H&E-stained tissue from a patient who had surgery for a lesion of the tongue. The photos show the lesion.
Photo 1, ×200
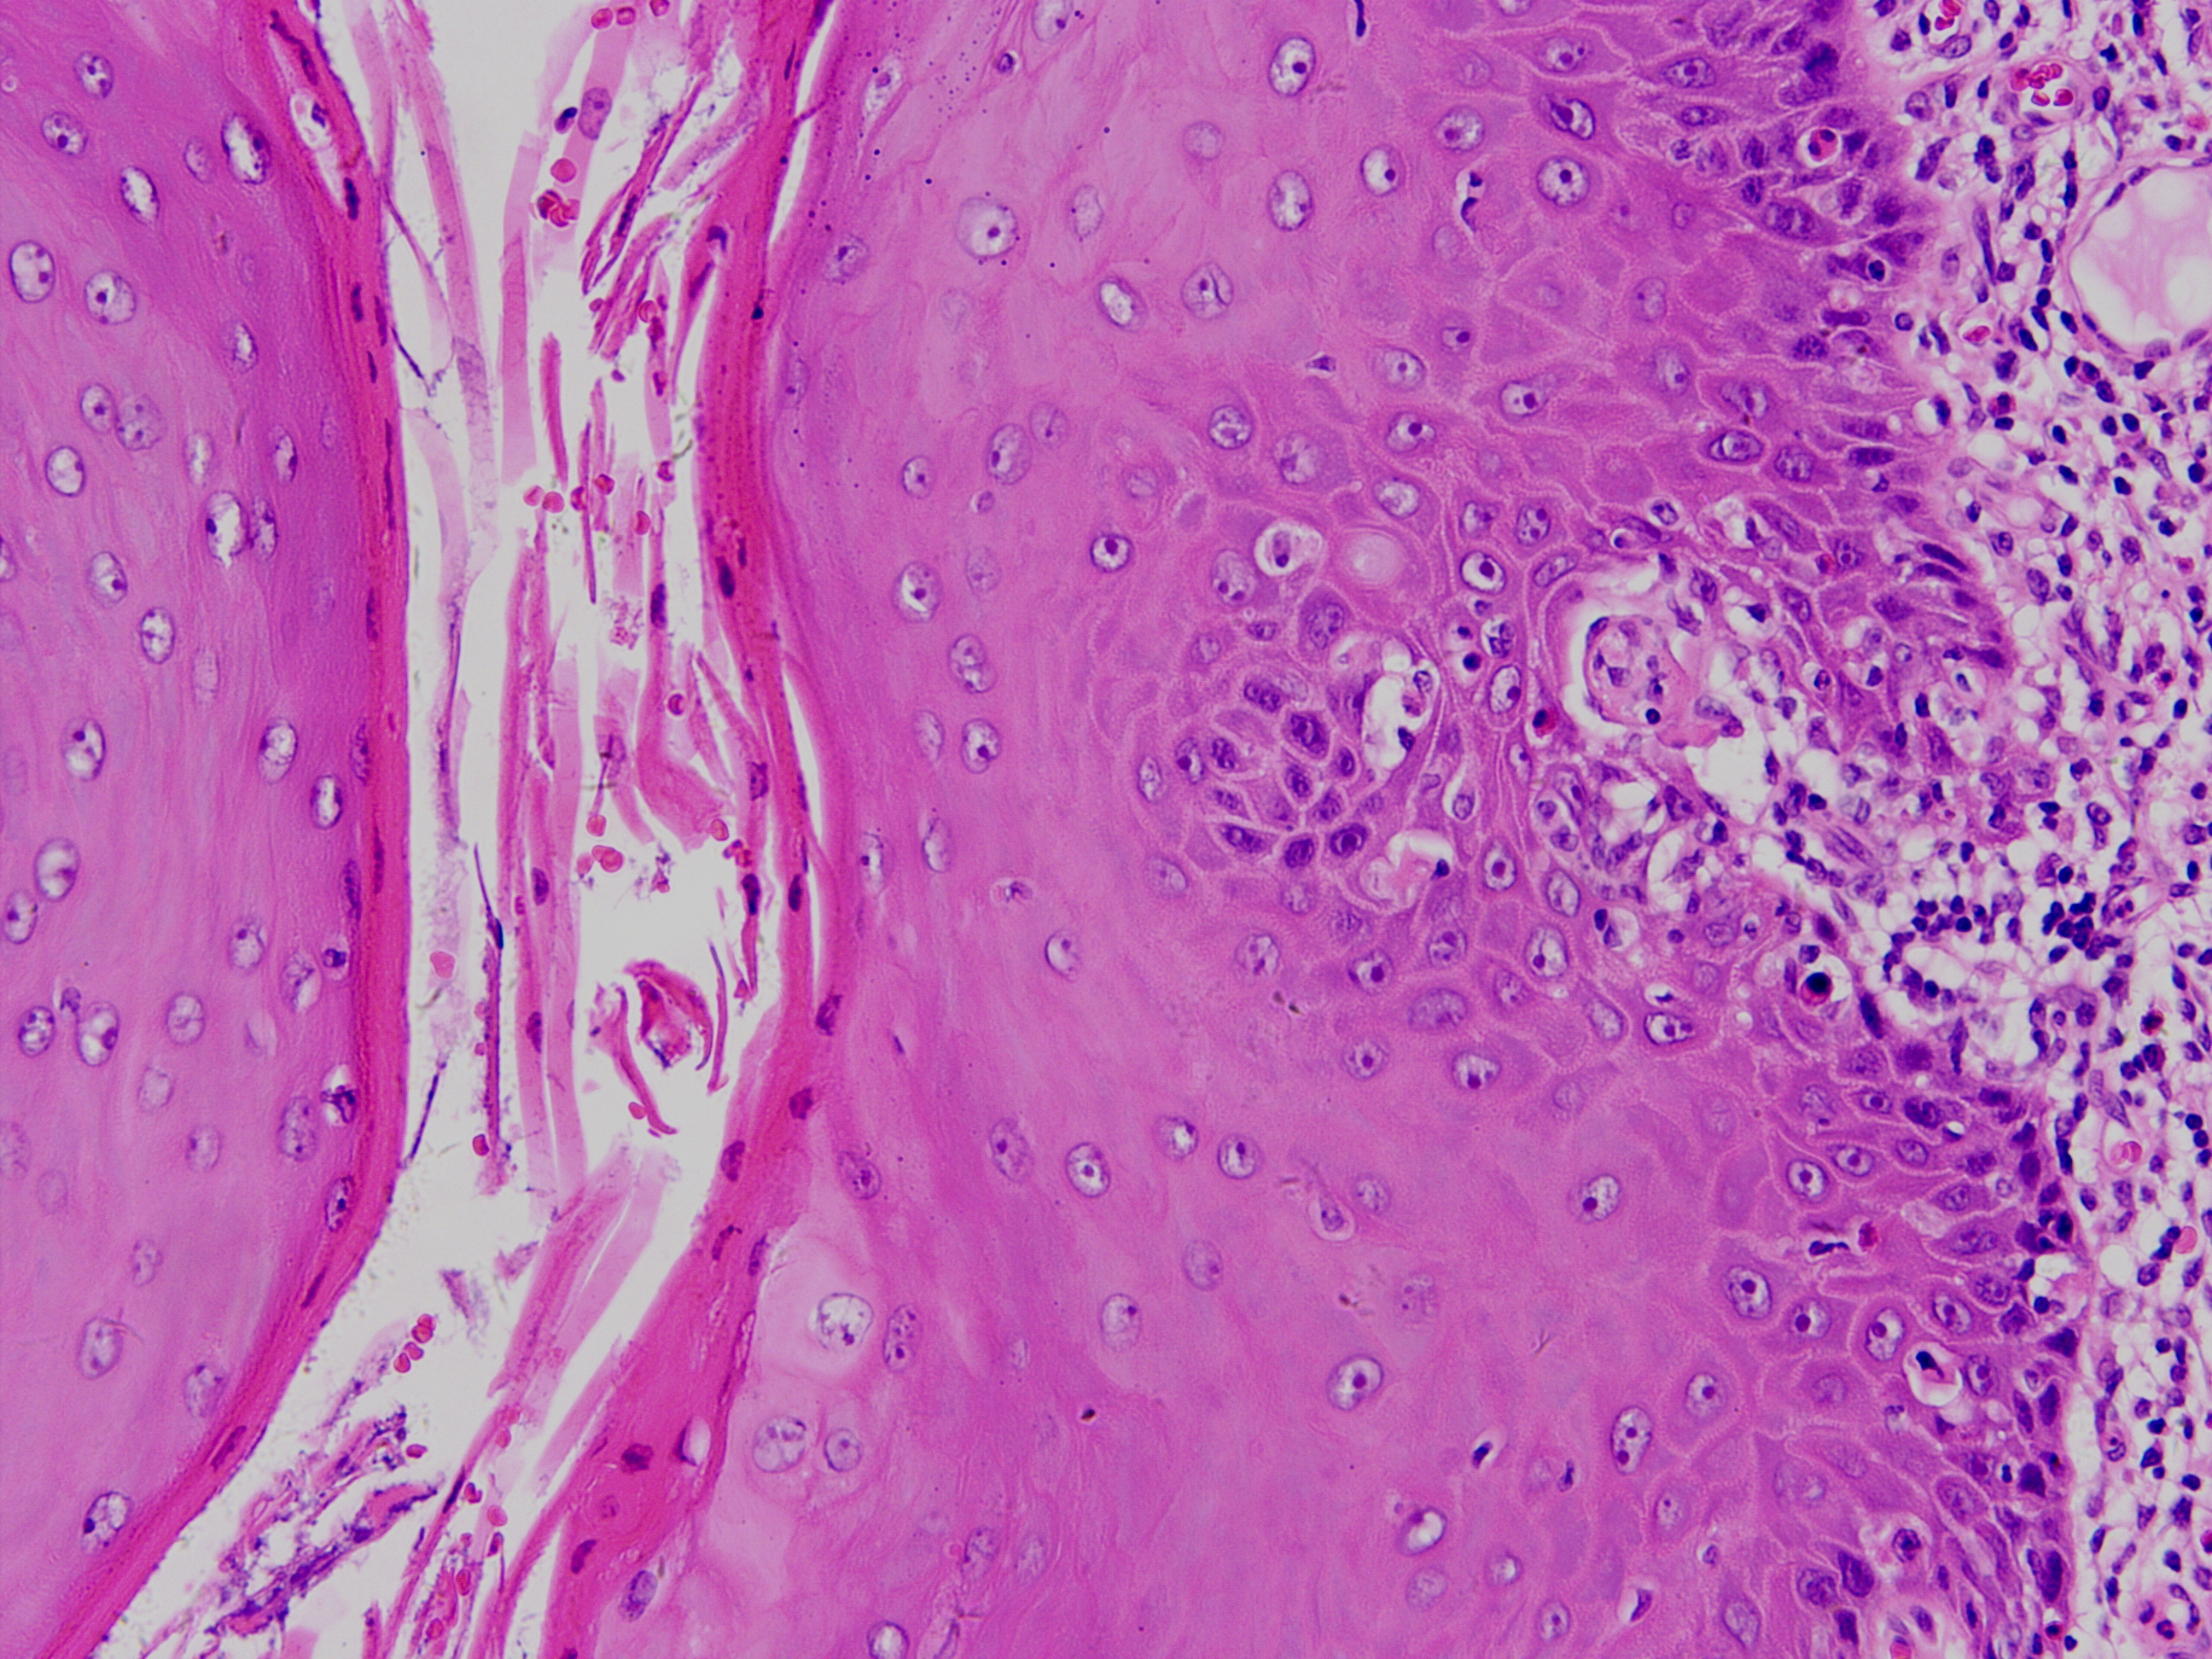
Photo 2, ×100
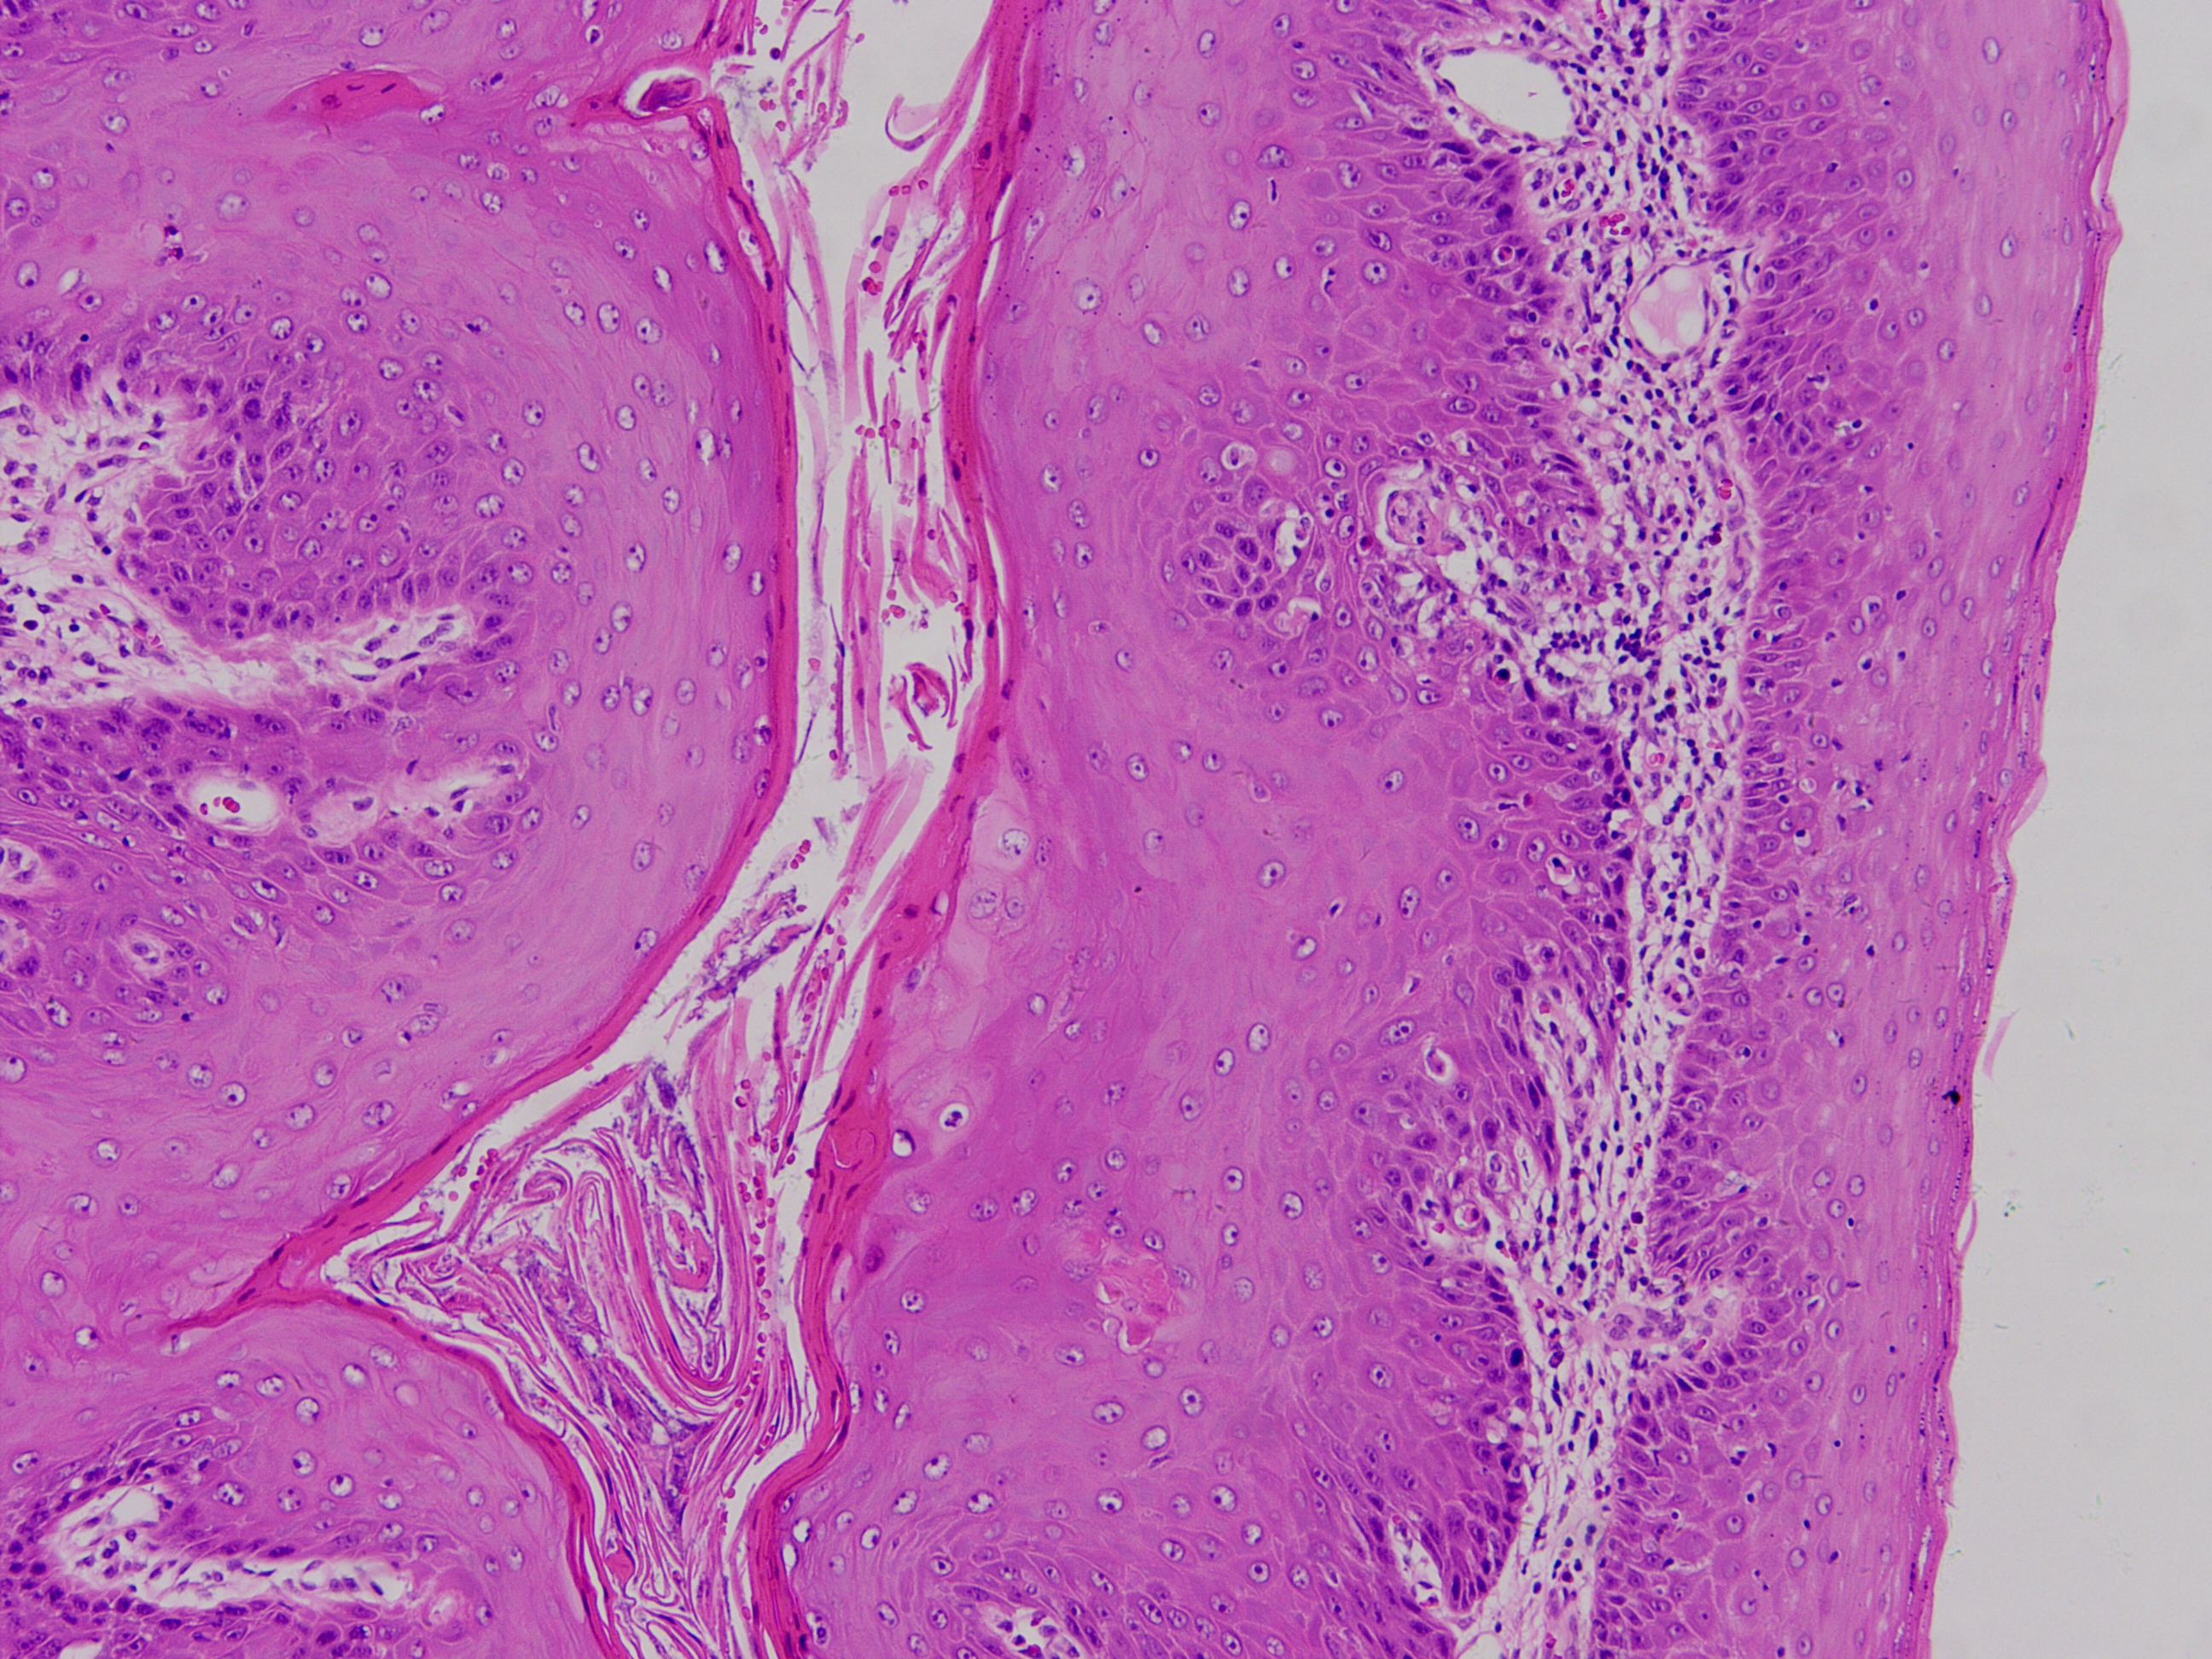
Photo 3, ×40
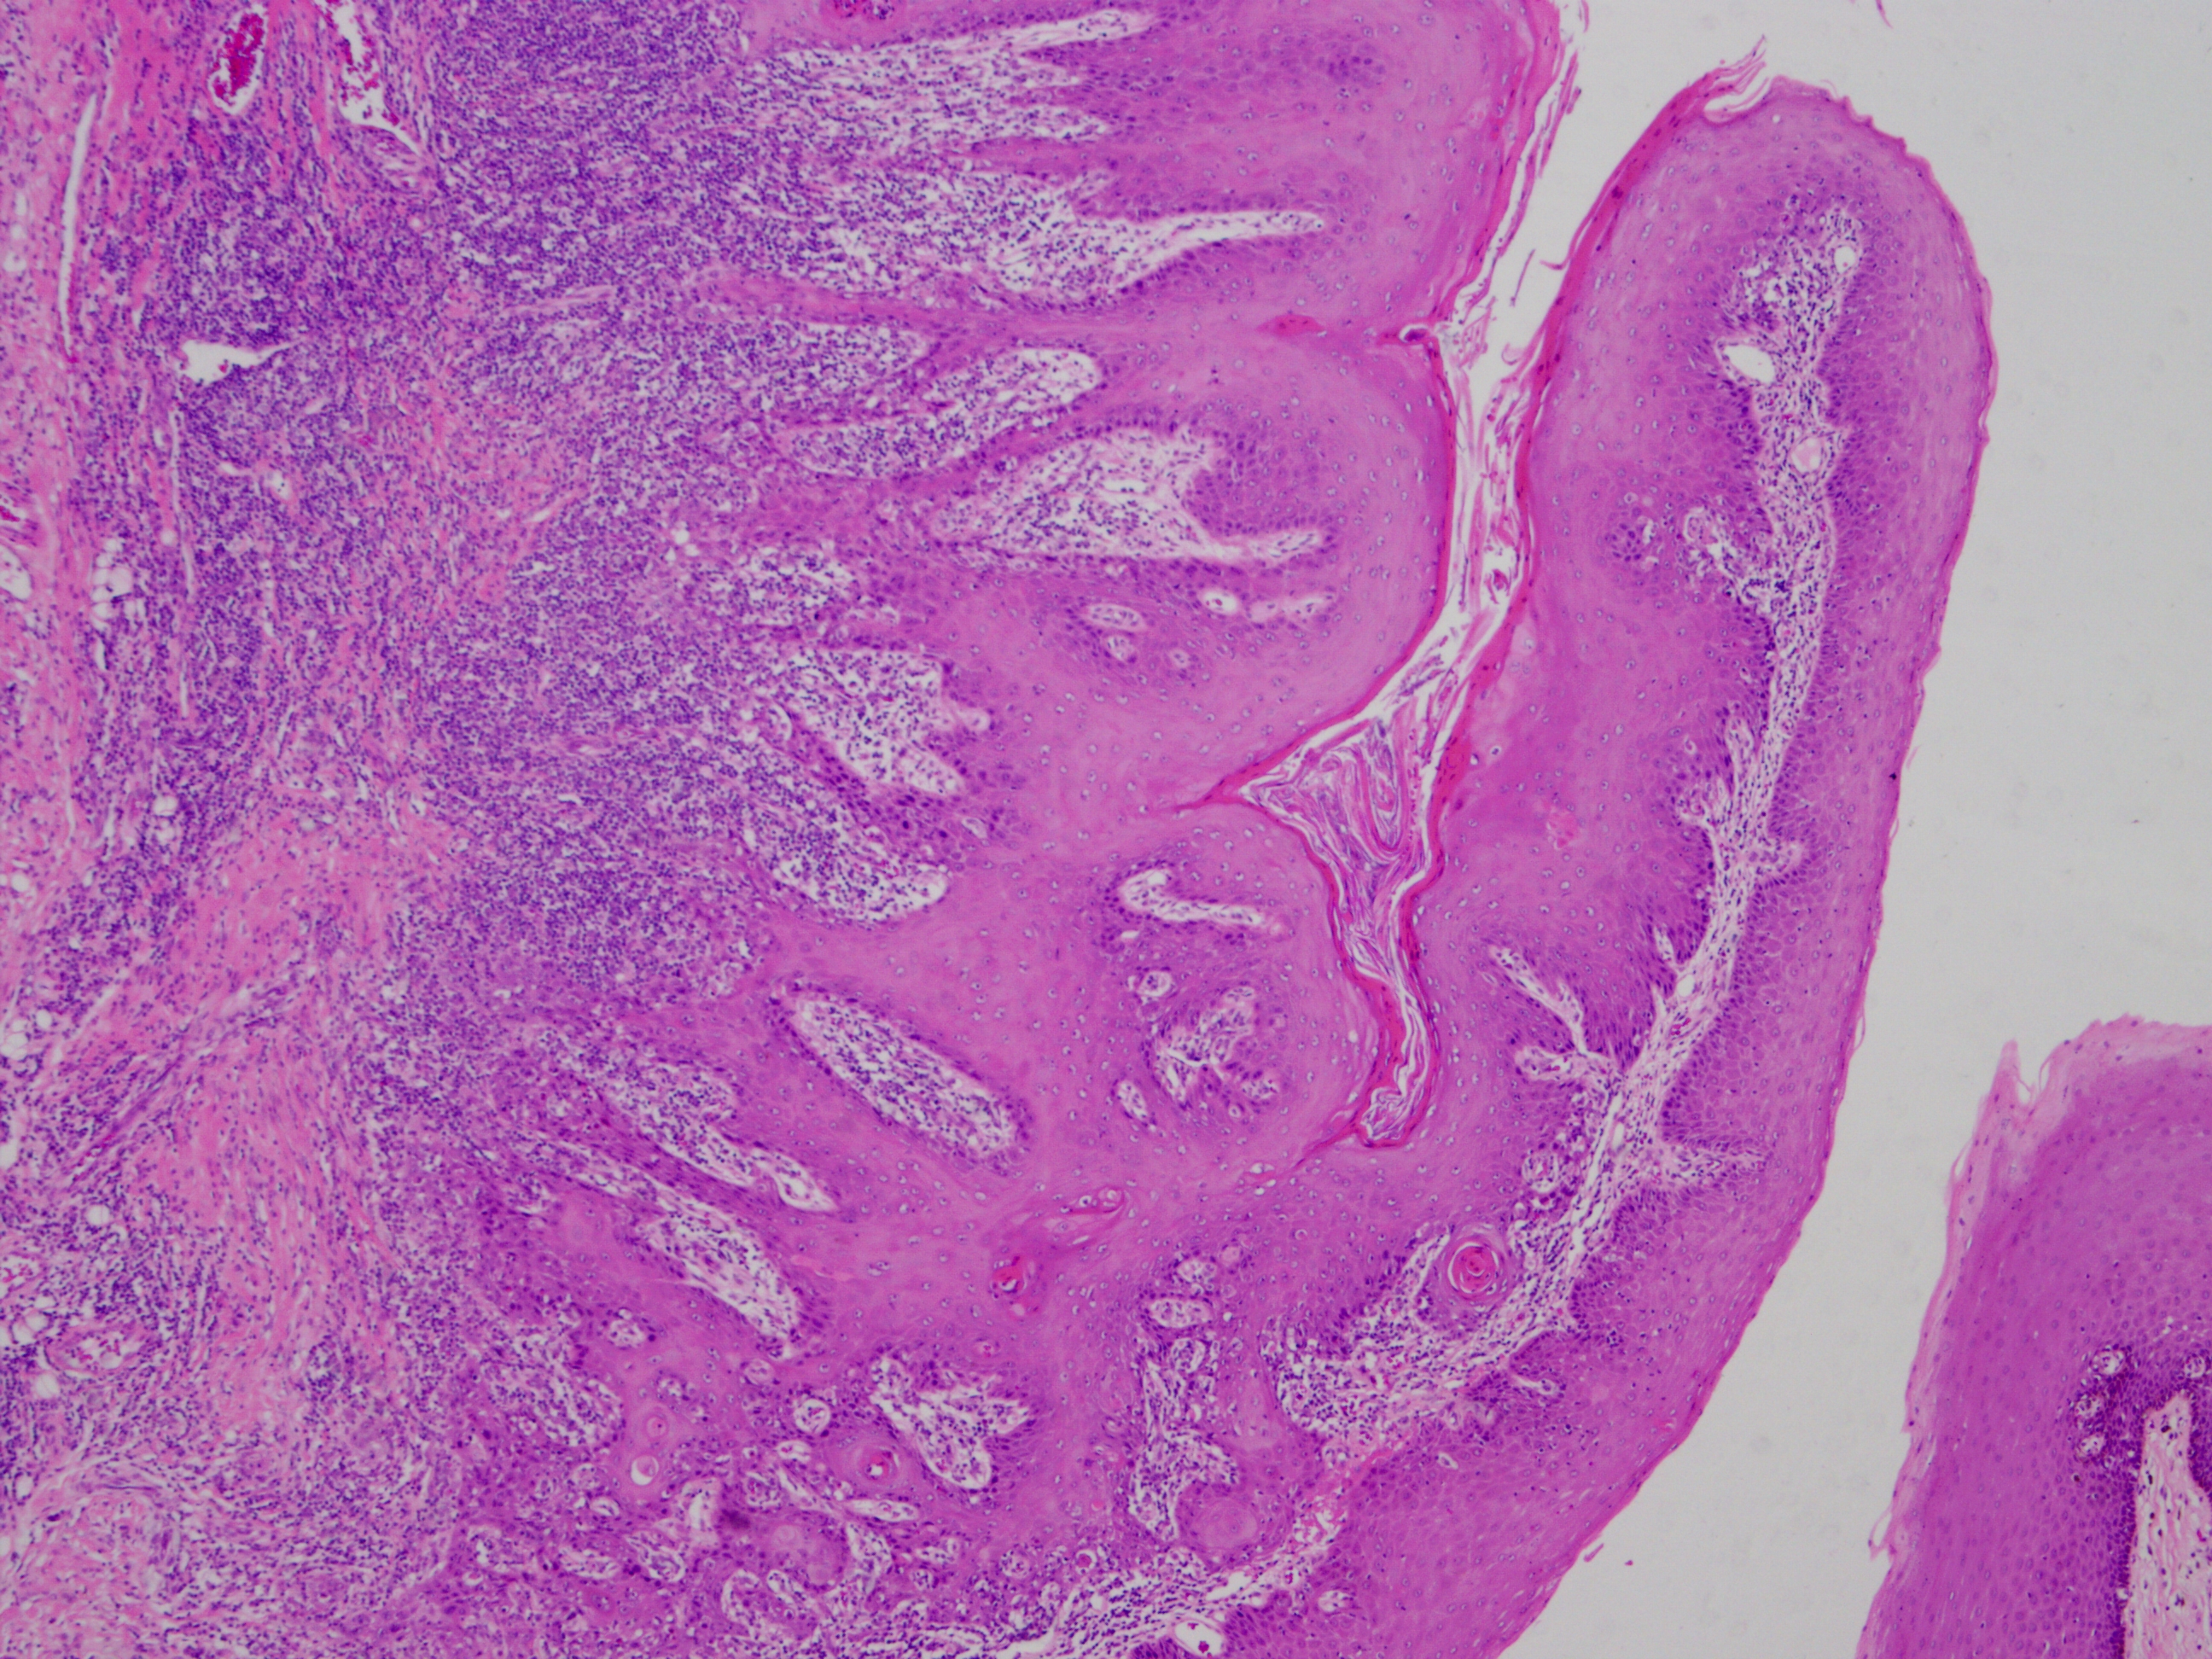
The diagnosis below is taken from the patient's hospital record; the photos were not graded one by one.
The tumor was diagnosed as squamous cell carcinoma (SCC), well differentiated.